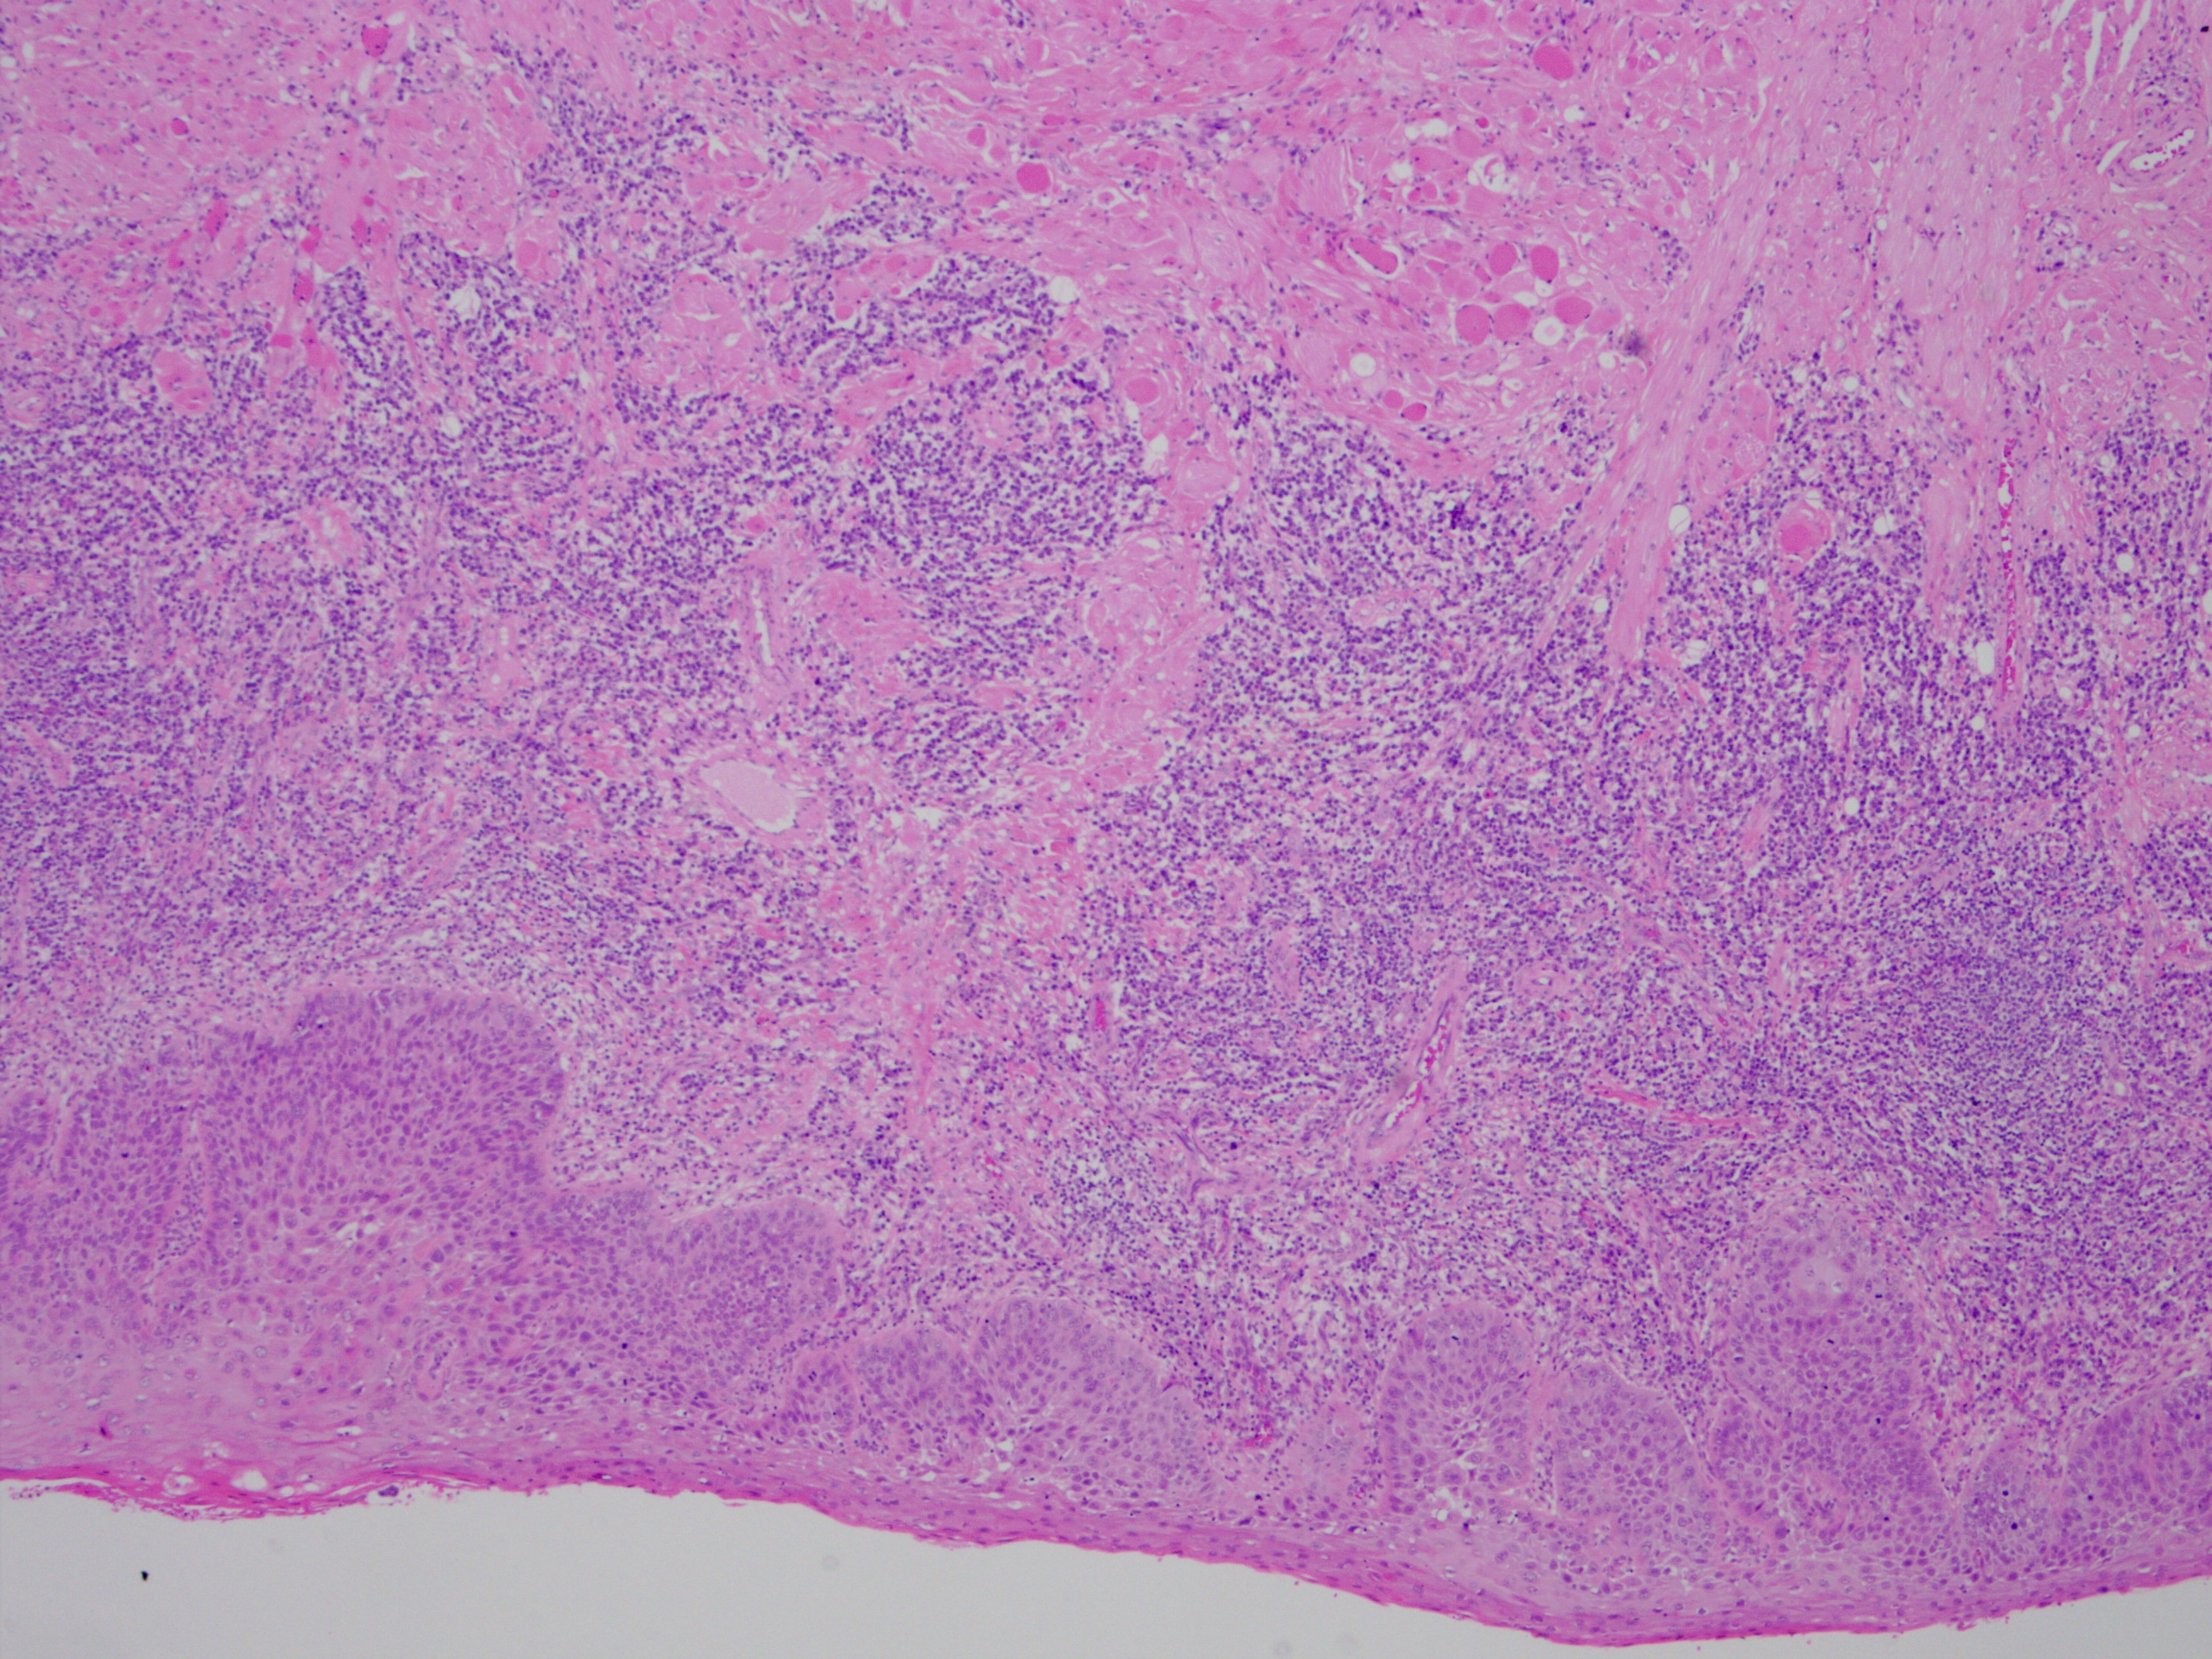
Image 1: H&E stain, original magnification x40.
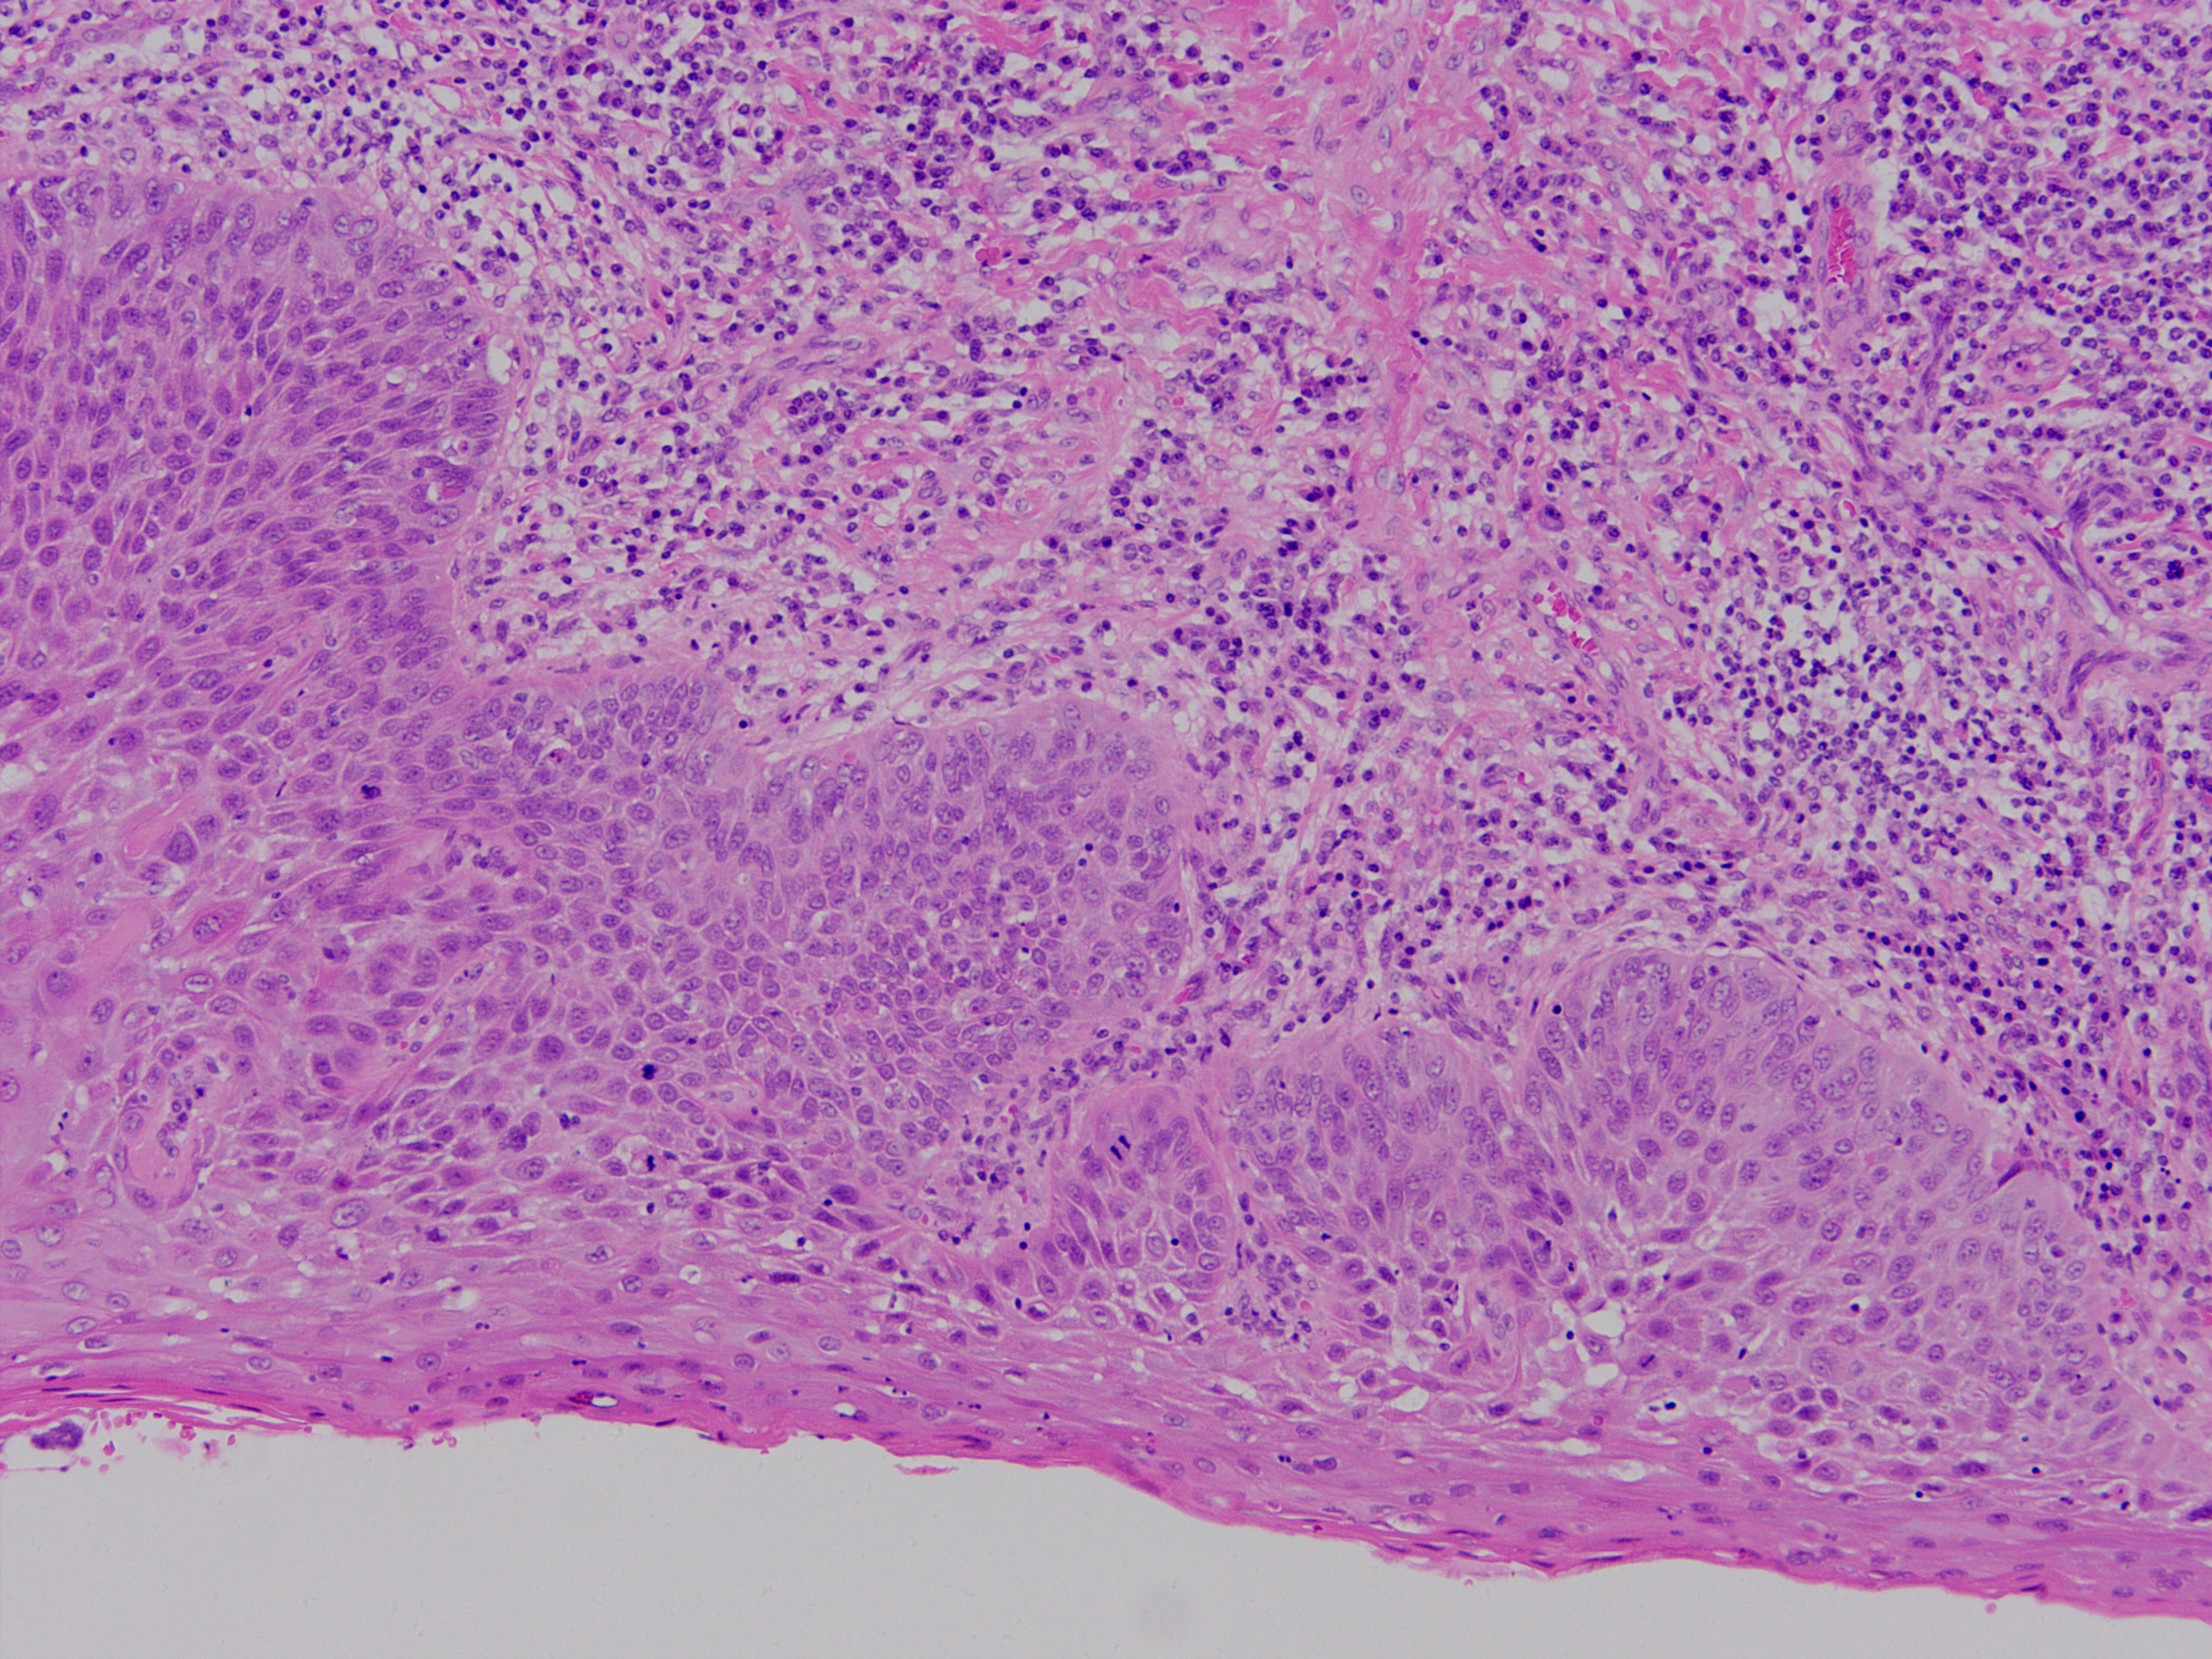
Image 2: H&E stain, original magnification x100.
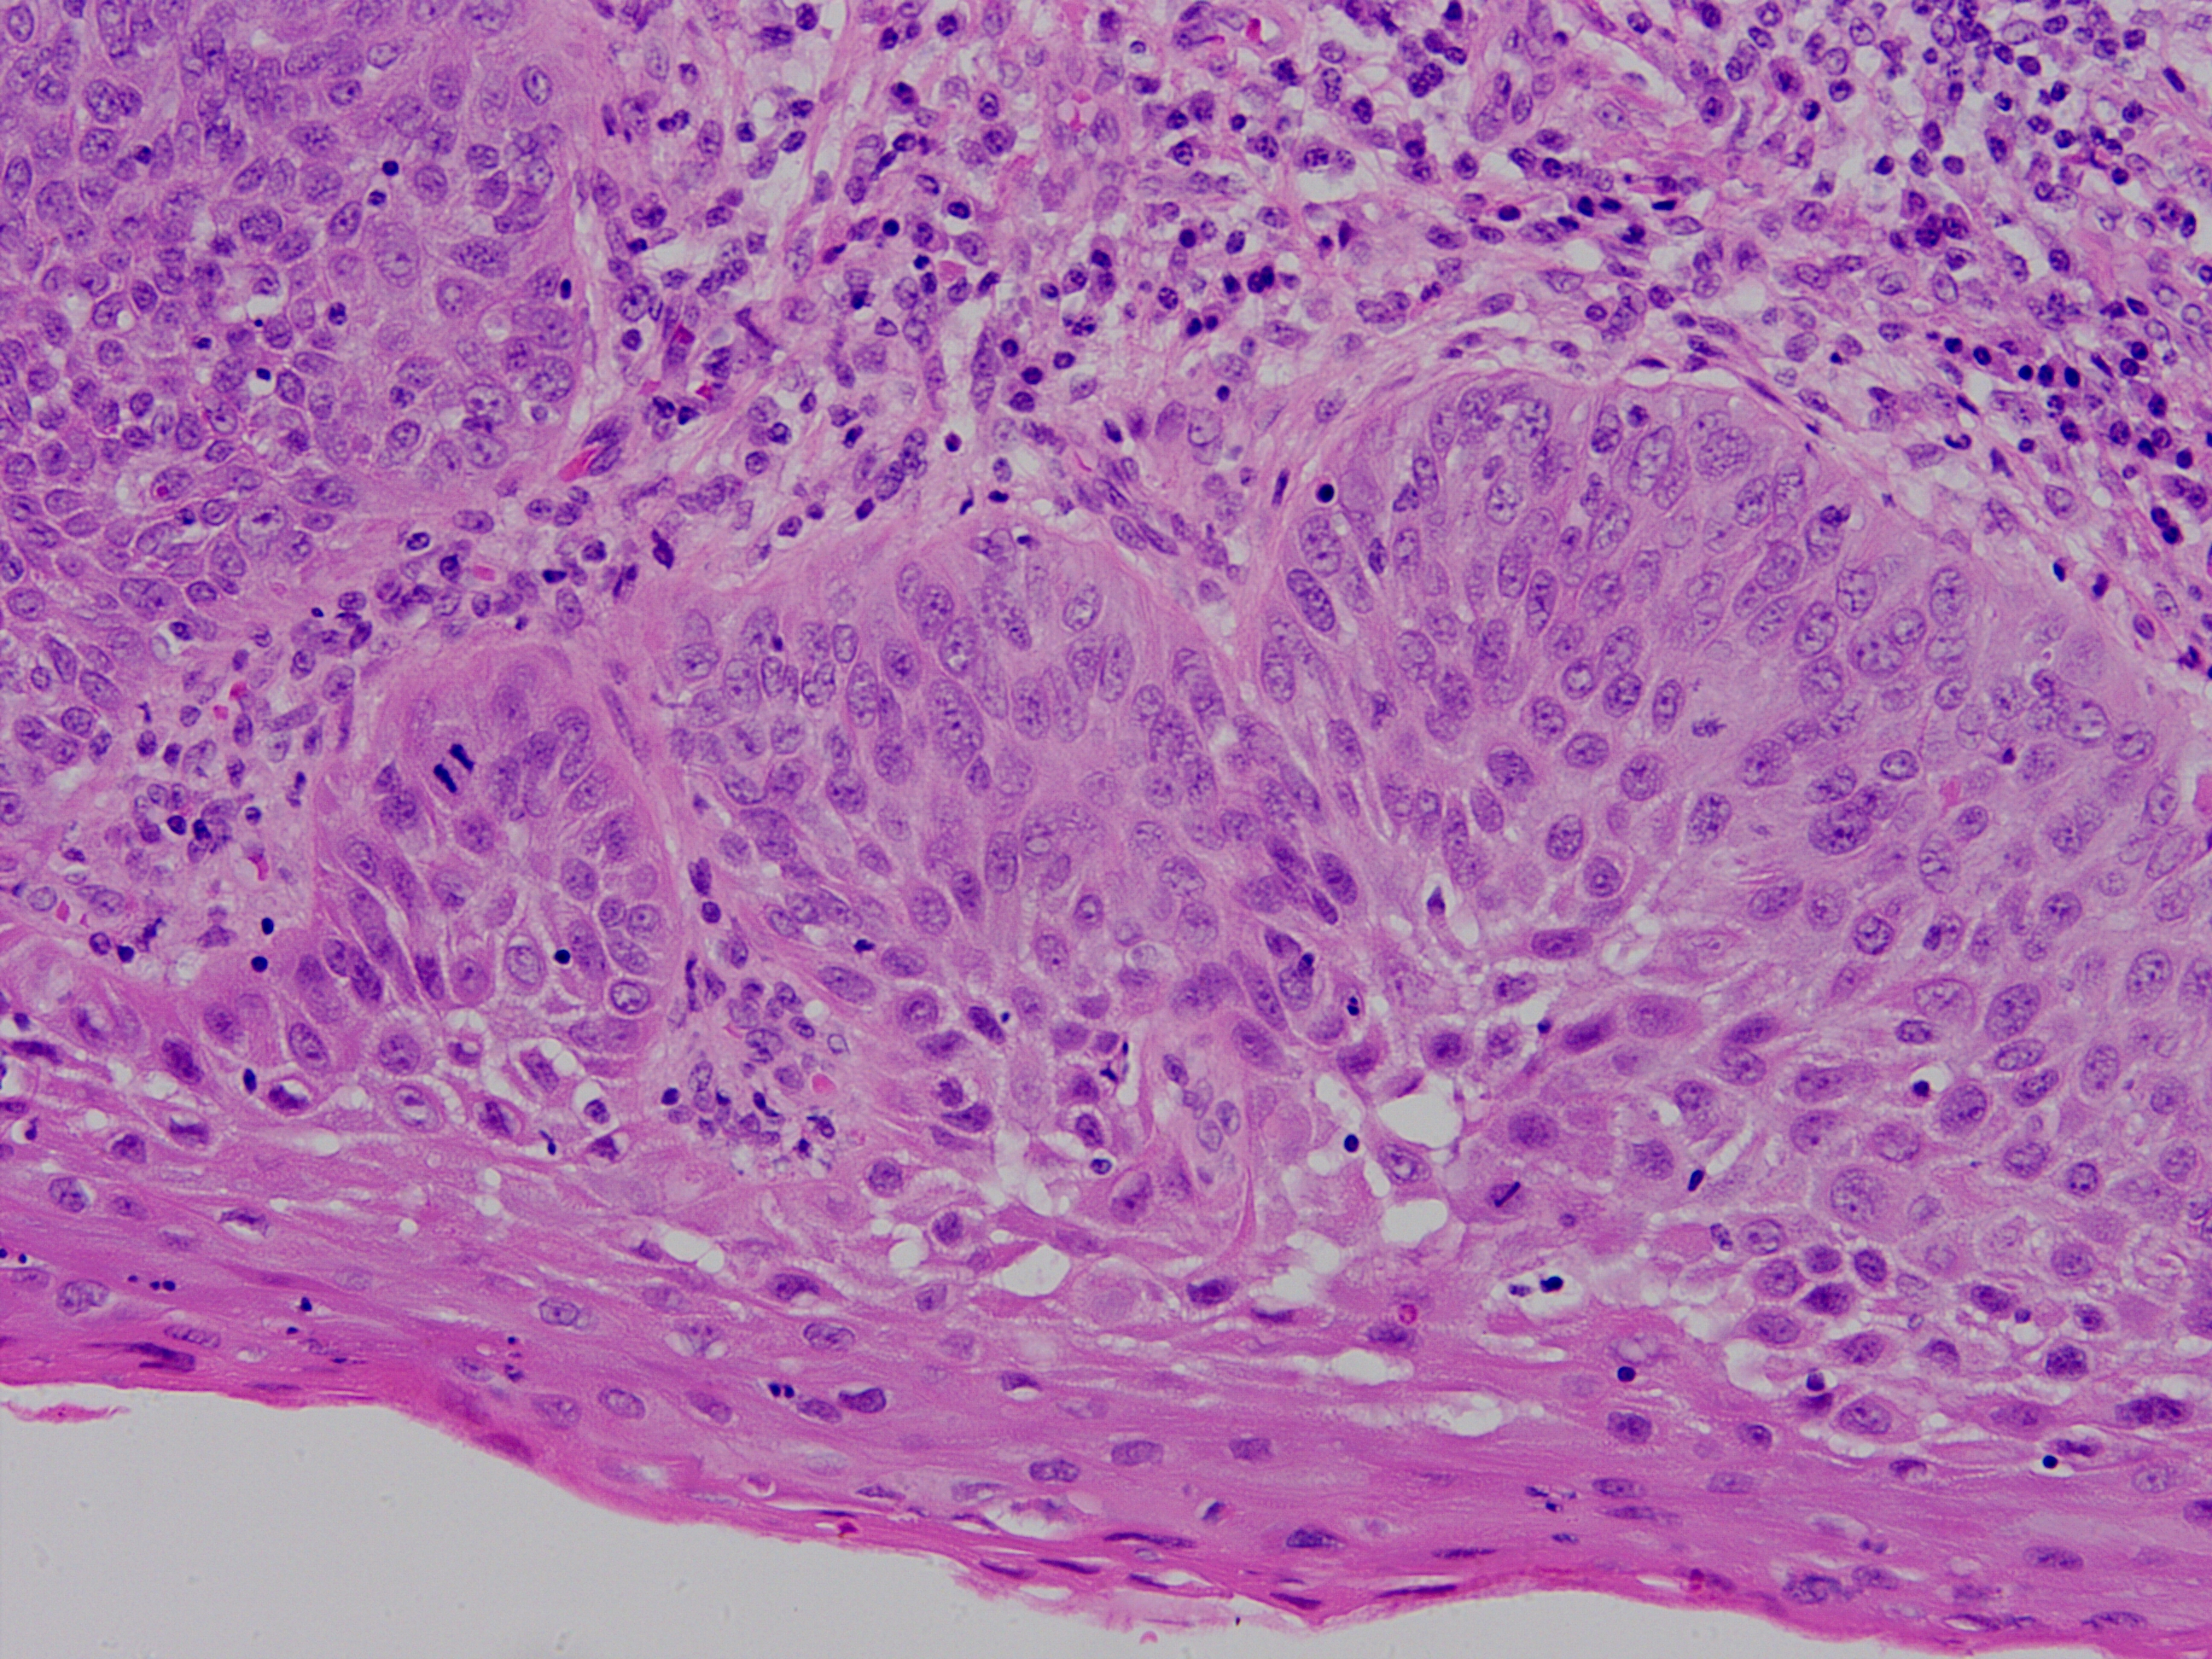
Image 3: H&E stain, original magnification x200.
Paraffin section from the tongue, H&E: three microscope photos from the tumor.
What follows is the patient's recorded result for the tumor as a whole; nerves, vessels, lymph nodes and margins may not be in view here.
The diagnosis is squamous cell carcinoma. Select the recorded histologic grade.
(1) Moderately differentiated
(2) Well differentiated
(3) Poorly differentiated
Answer: (1) Moderately differentiated.
Recorded findings include lymph node metastasis. The record does not list vascular invasion or perineural invasion. The surgical margin was recorded as clear of tumor.